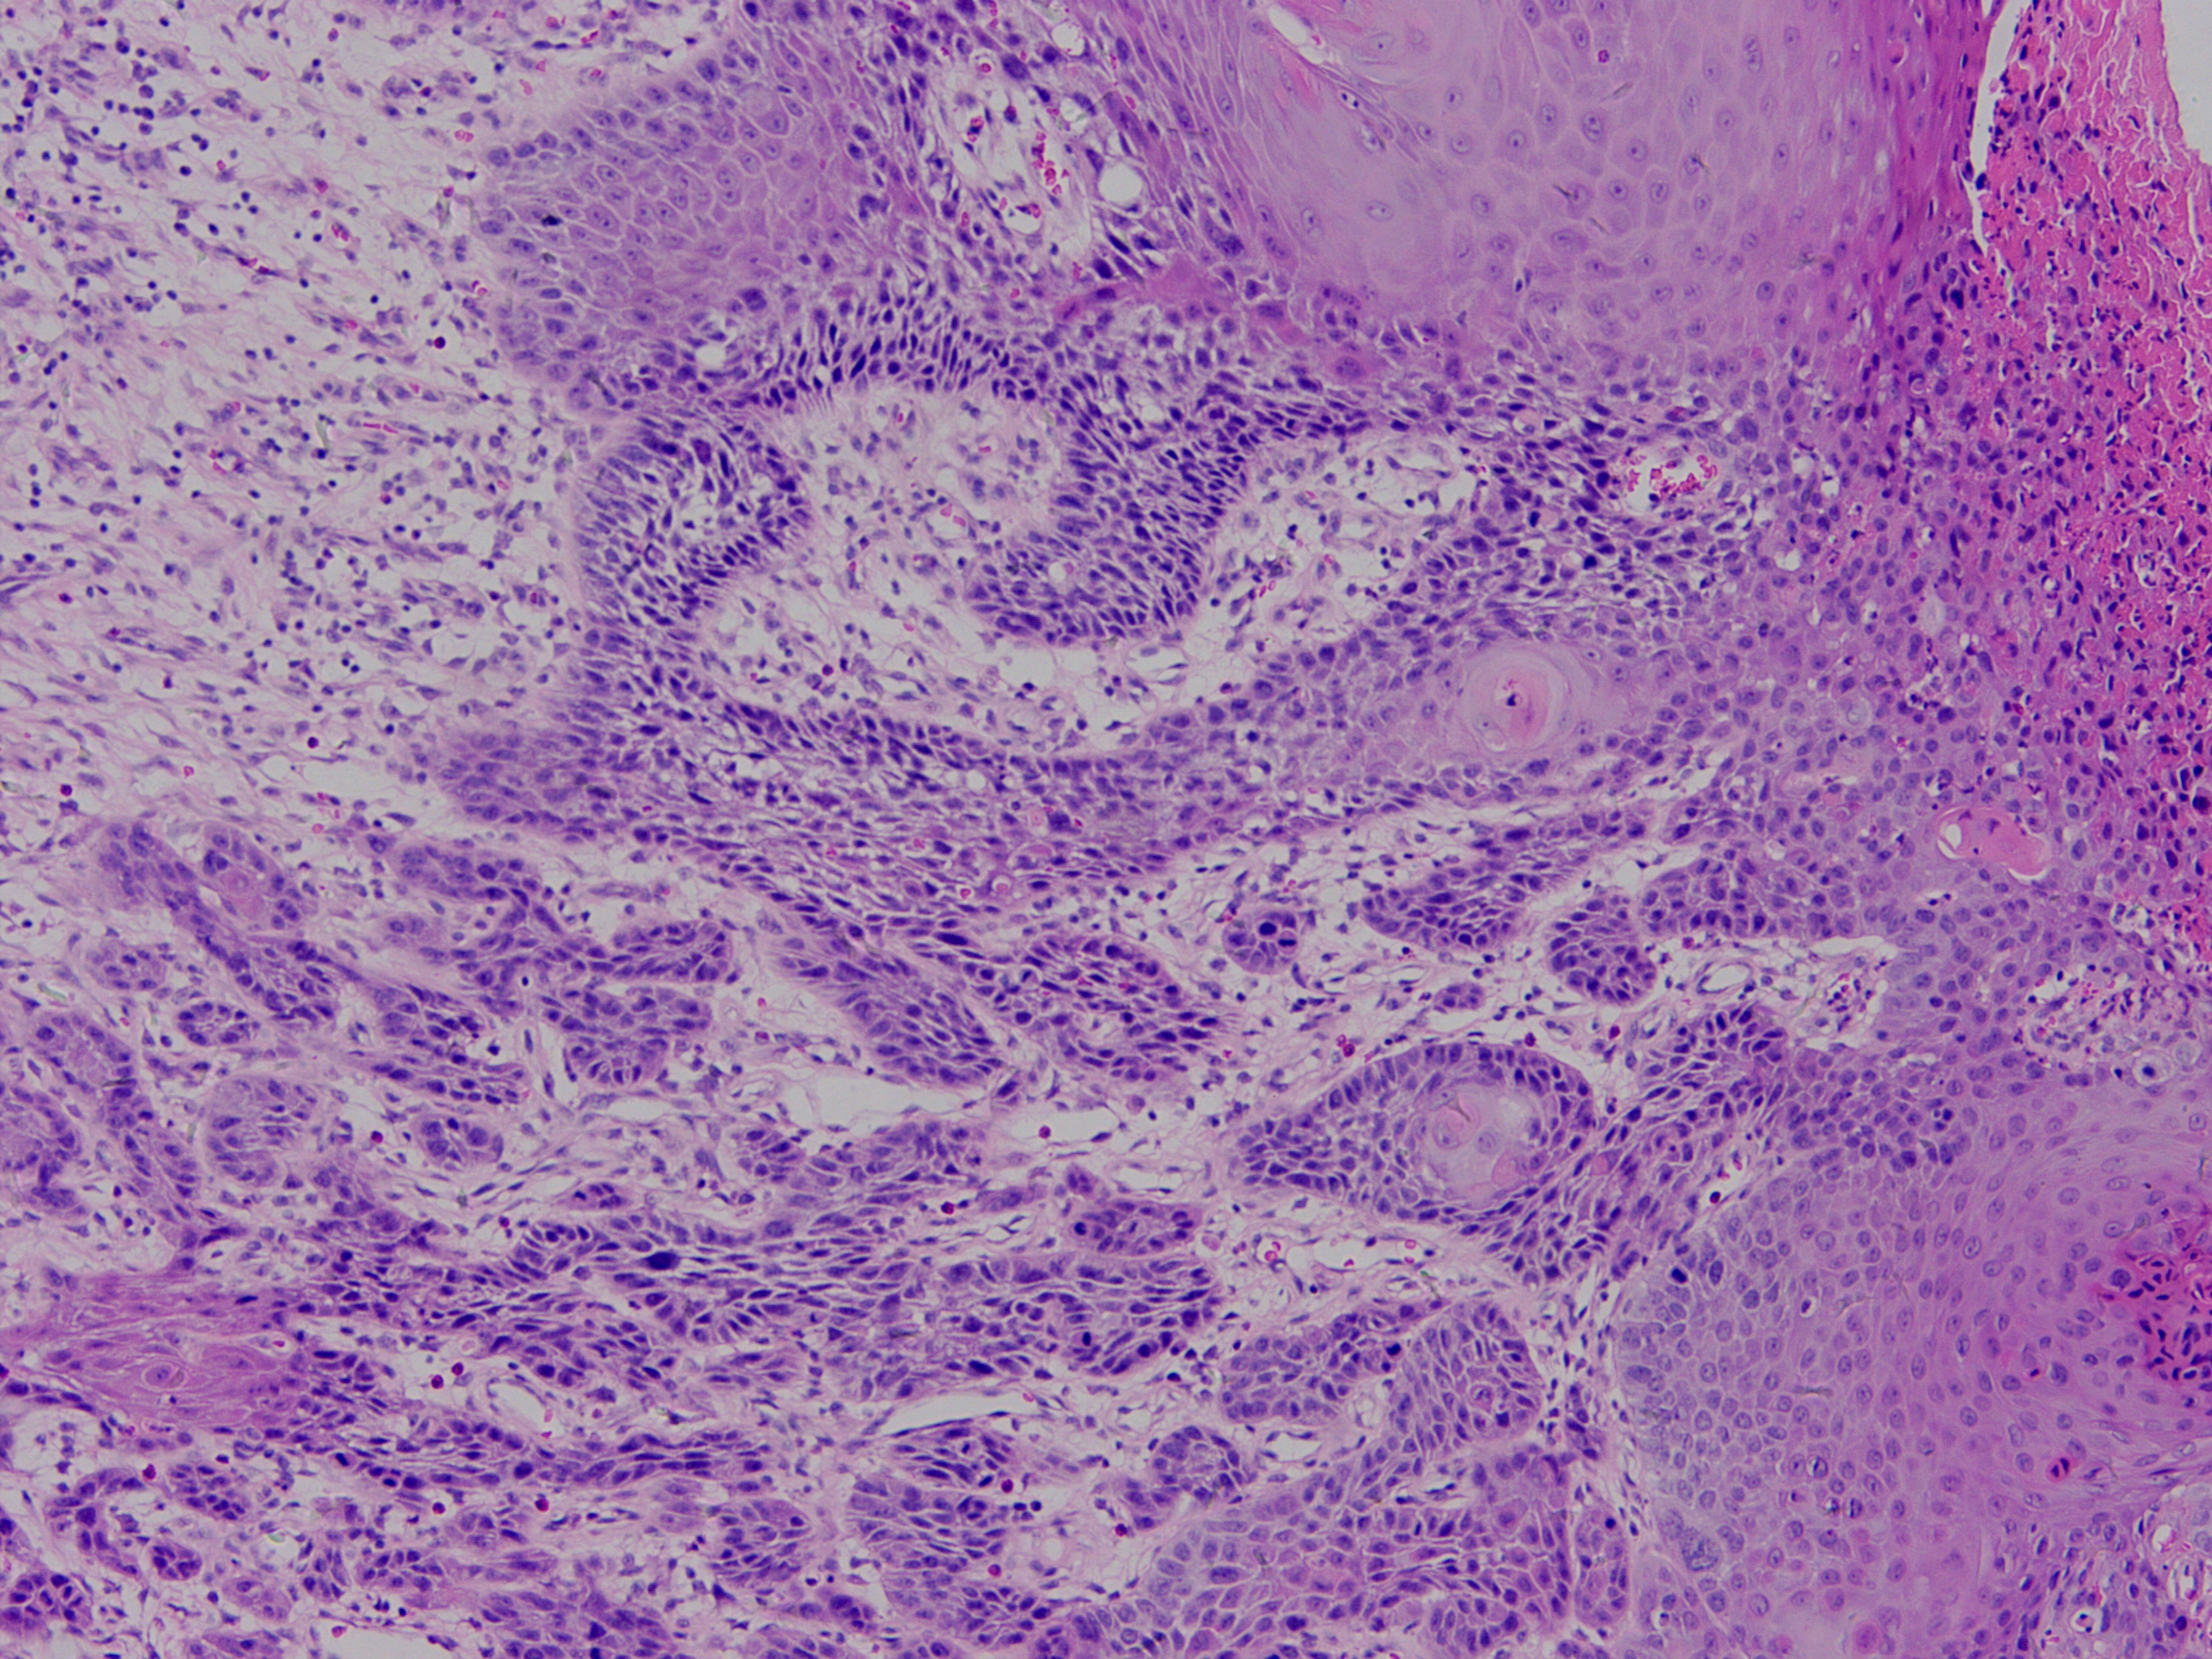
Image 1: H&E stain, original magnification ×100.
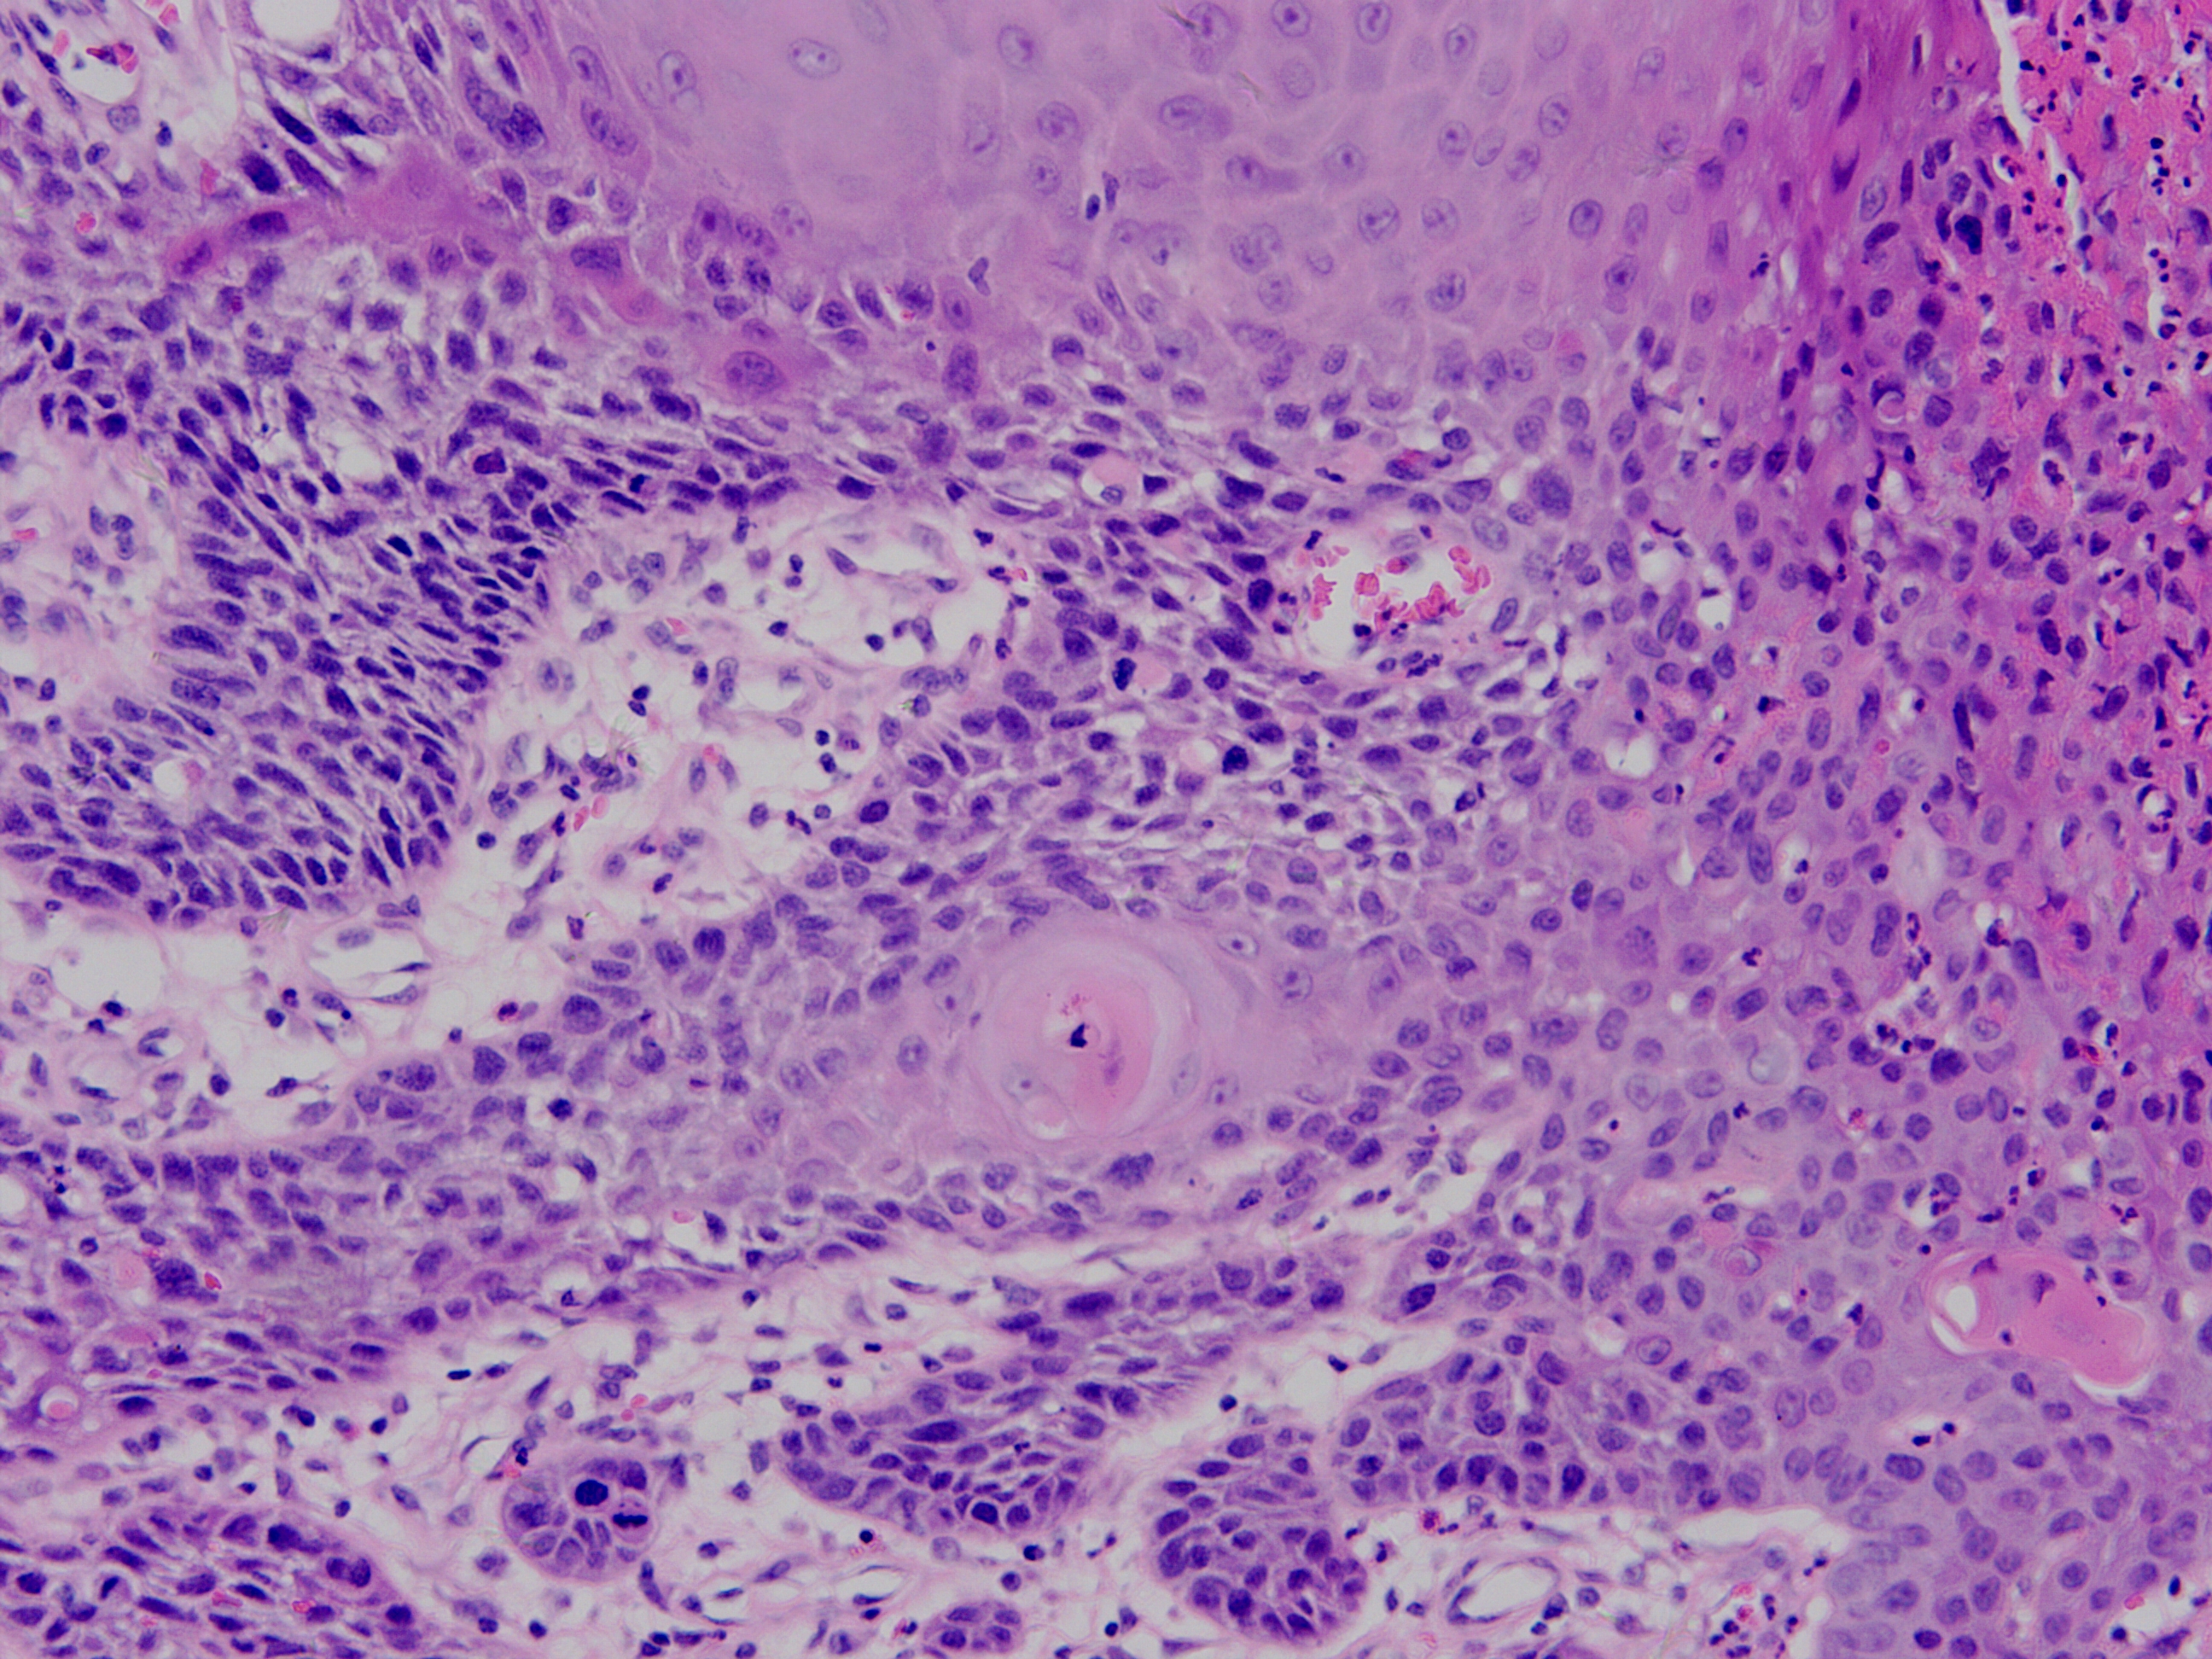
Image 2: H&E stain, original magnification ×200.
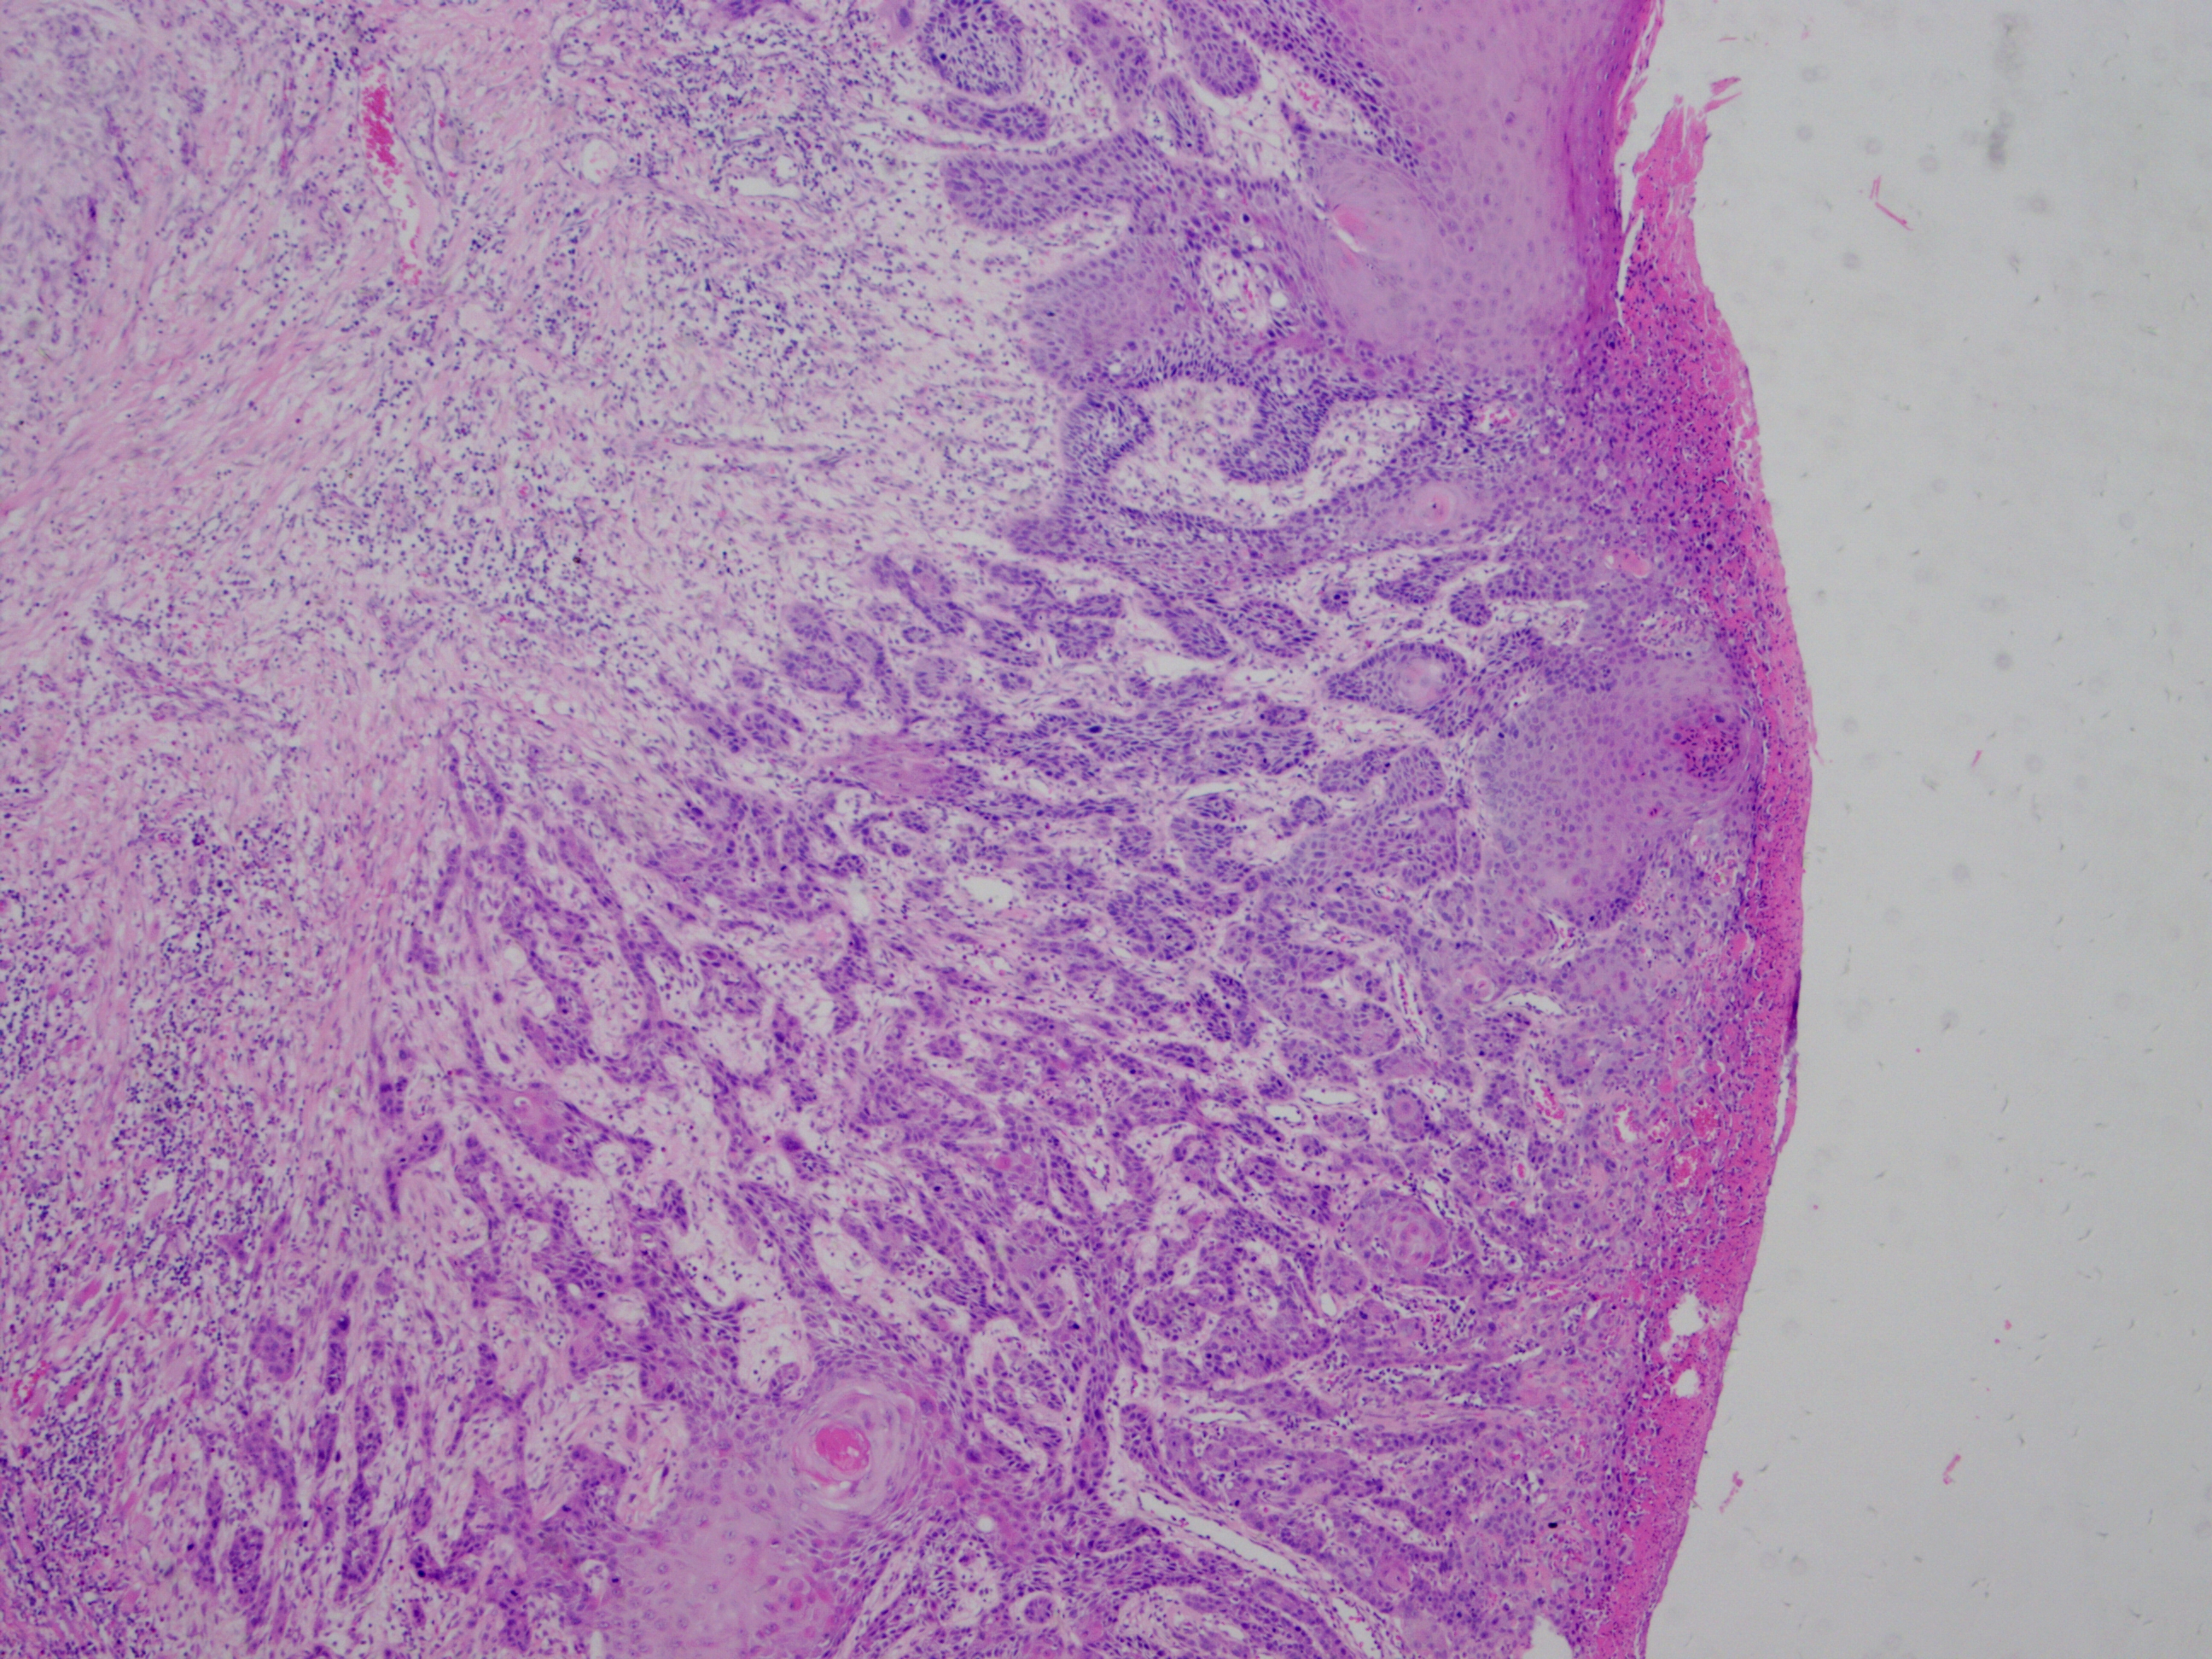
Image 3: H&E stain, original magnification ×40.
Three views of one area: a lesion removed from the tongue, stained with H&E, showing the tumor.
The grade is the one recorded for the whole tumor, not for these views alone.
The recorded diagnosis is moderately differentiated oral squamous cell carcinoma.